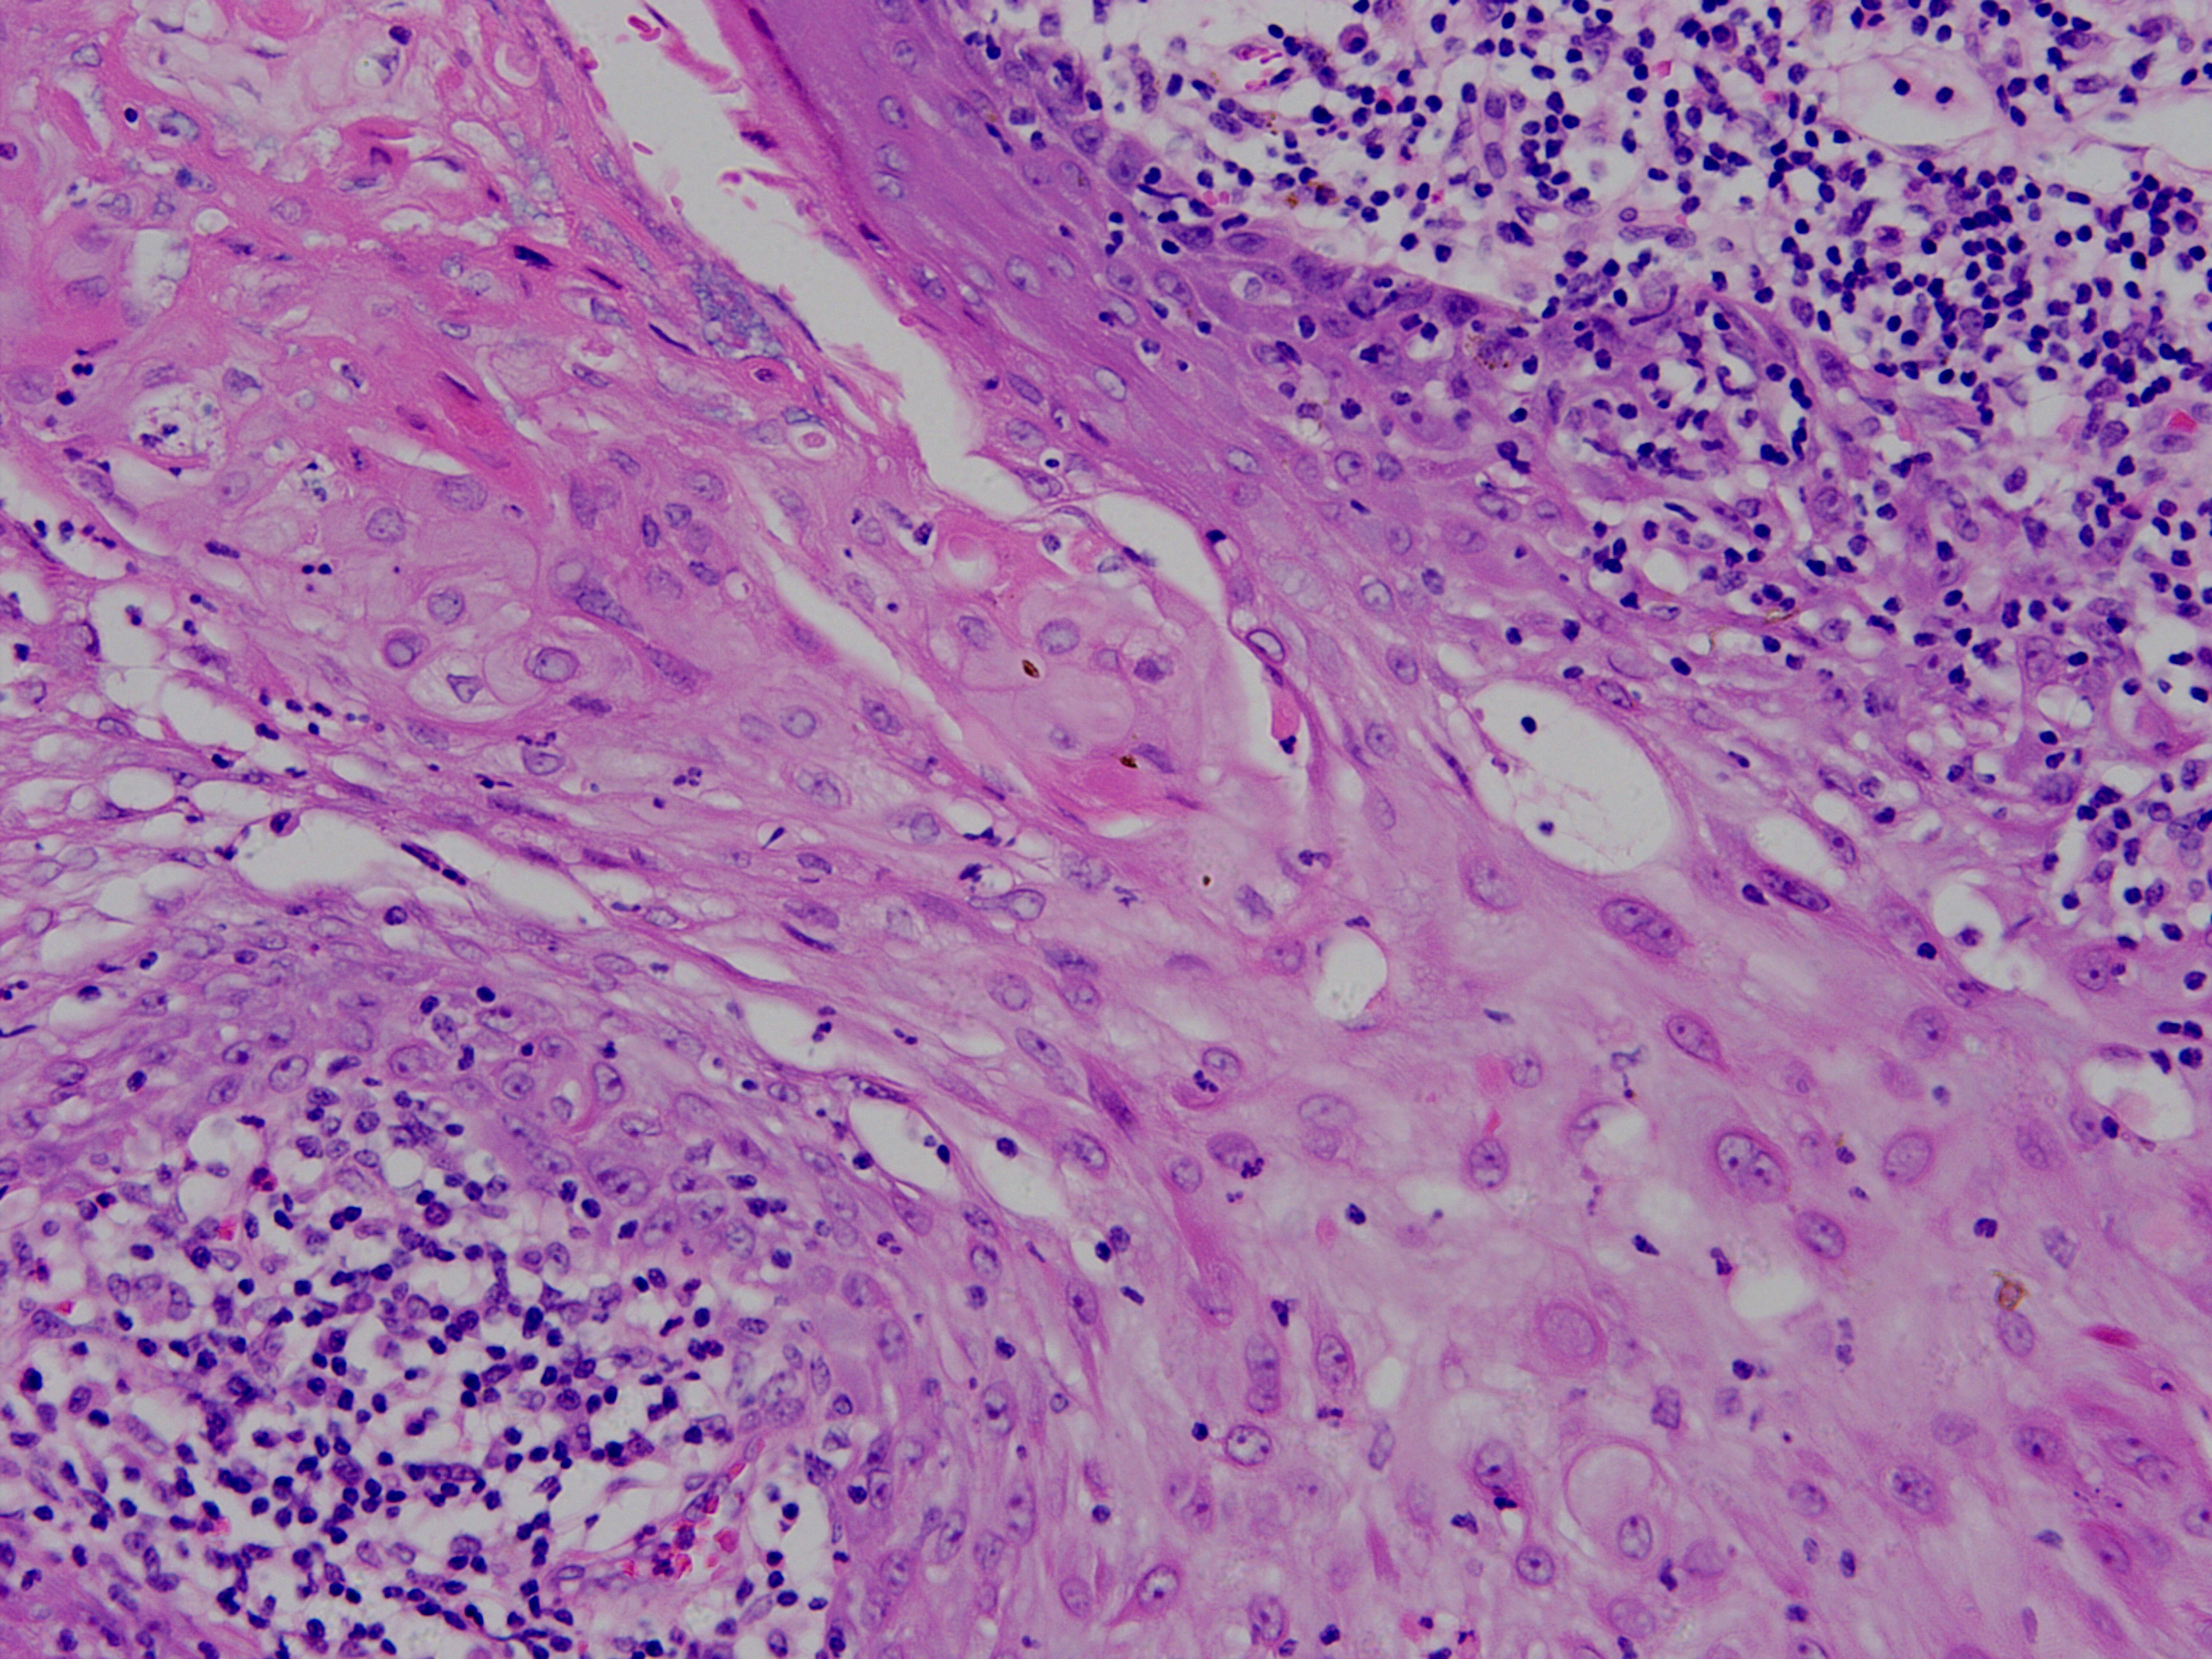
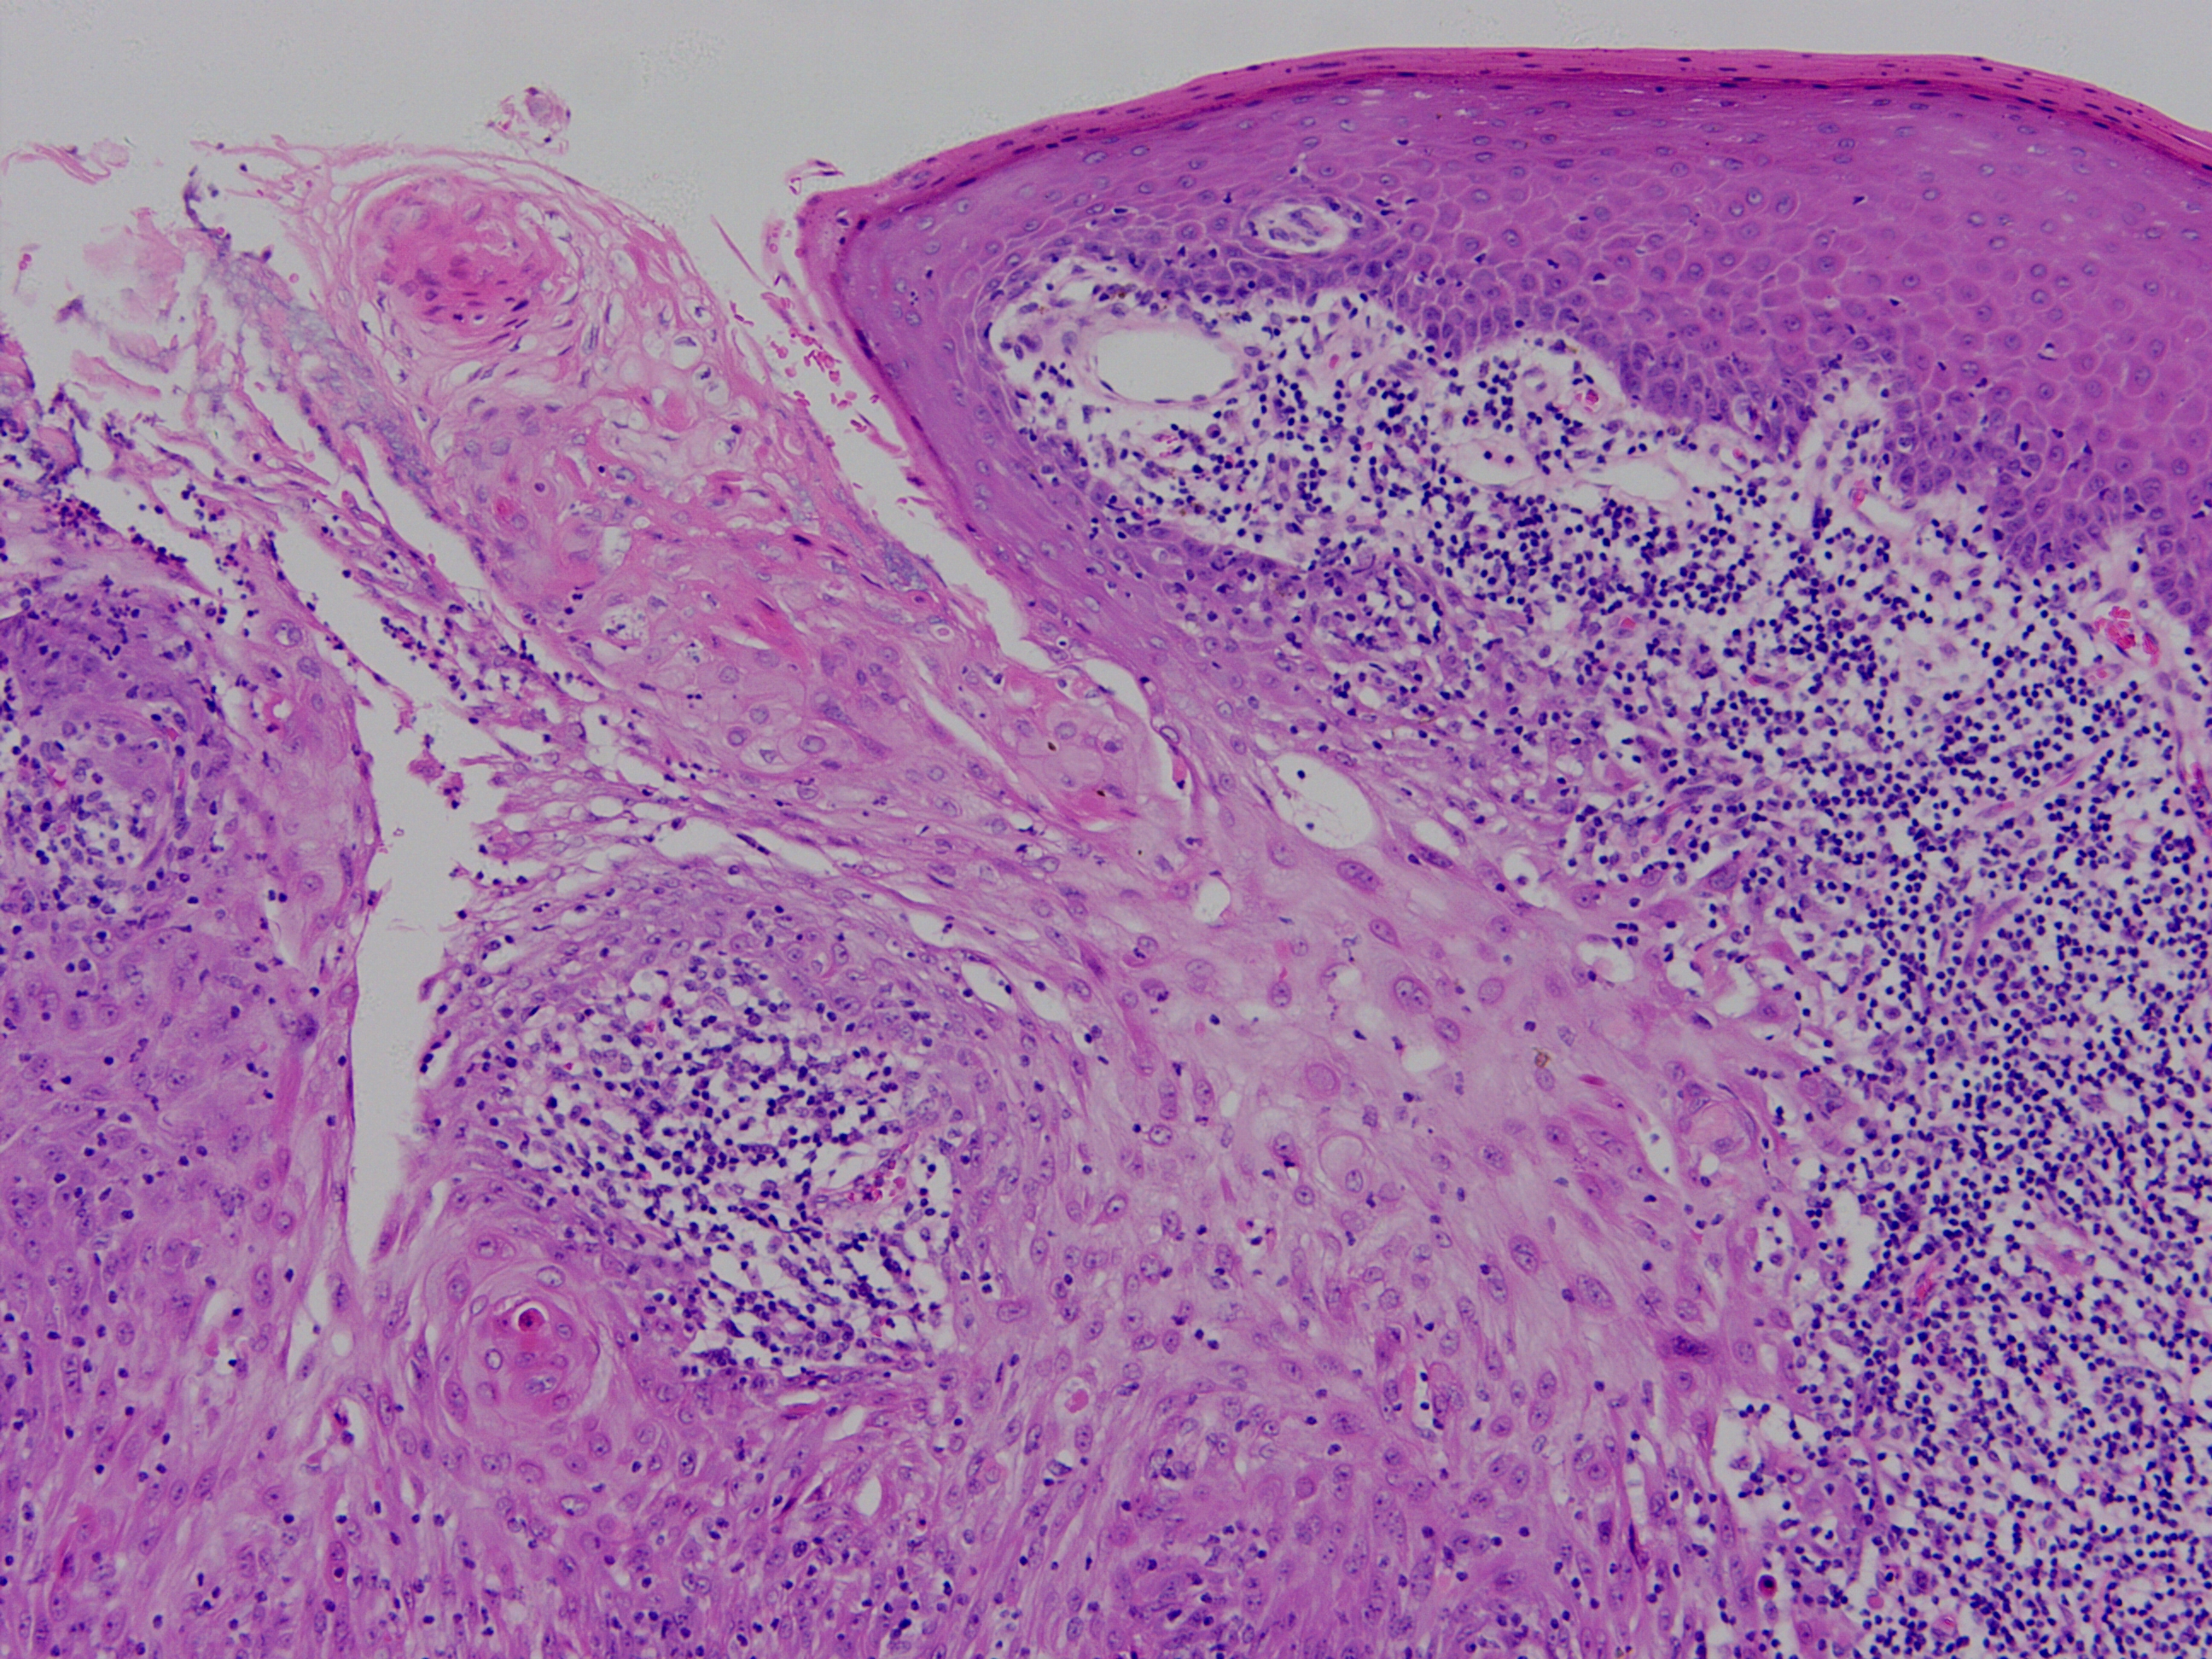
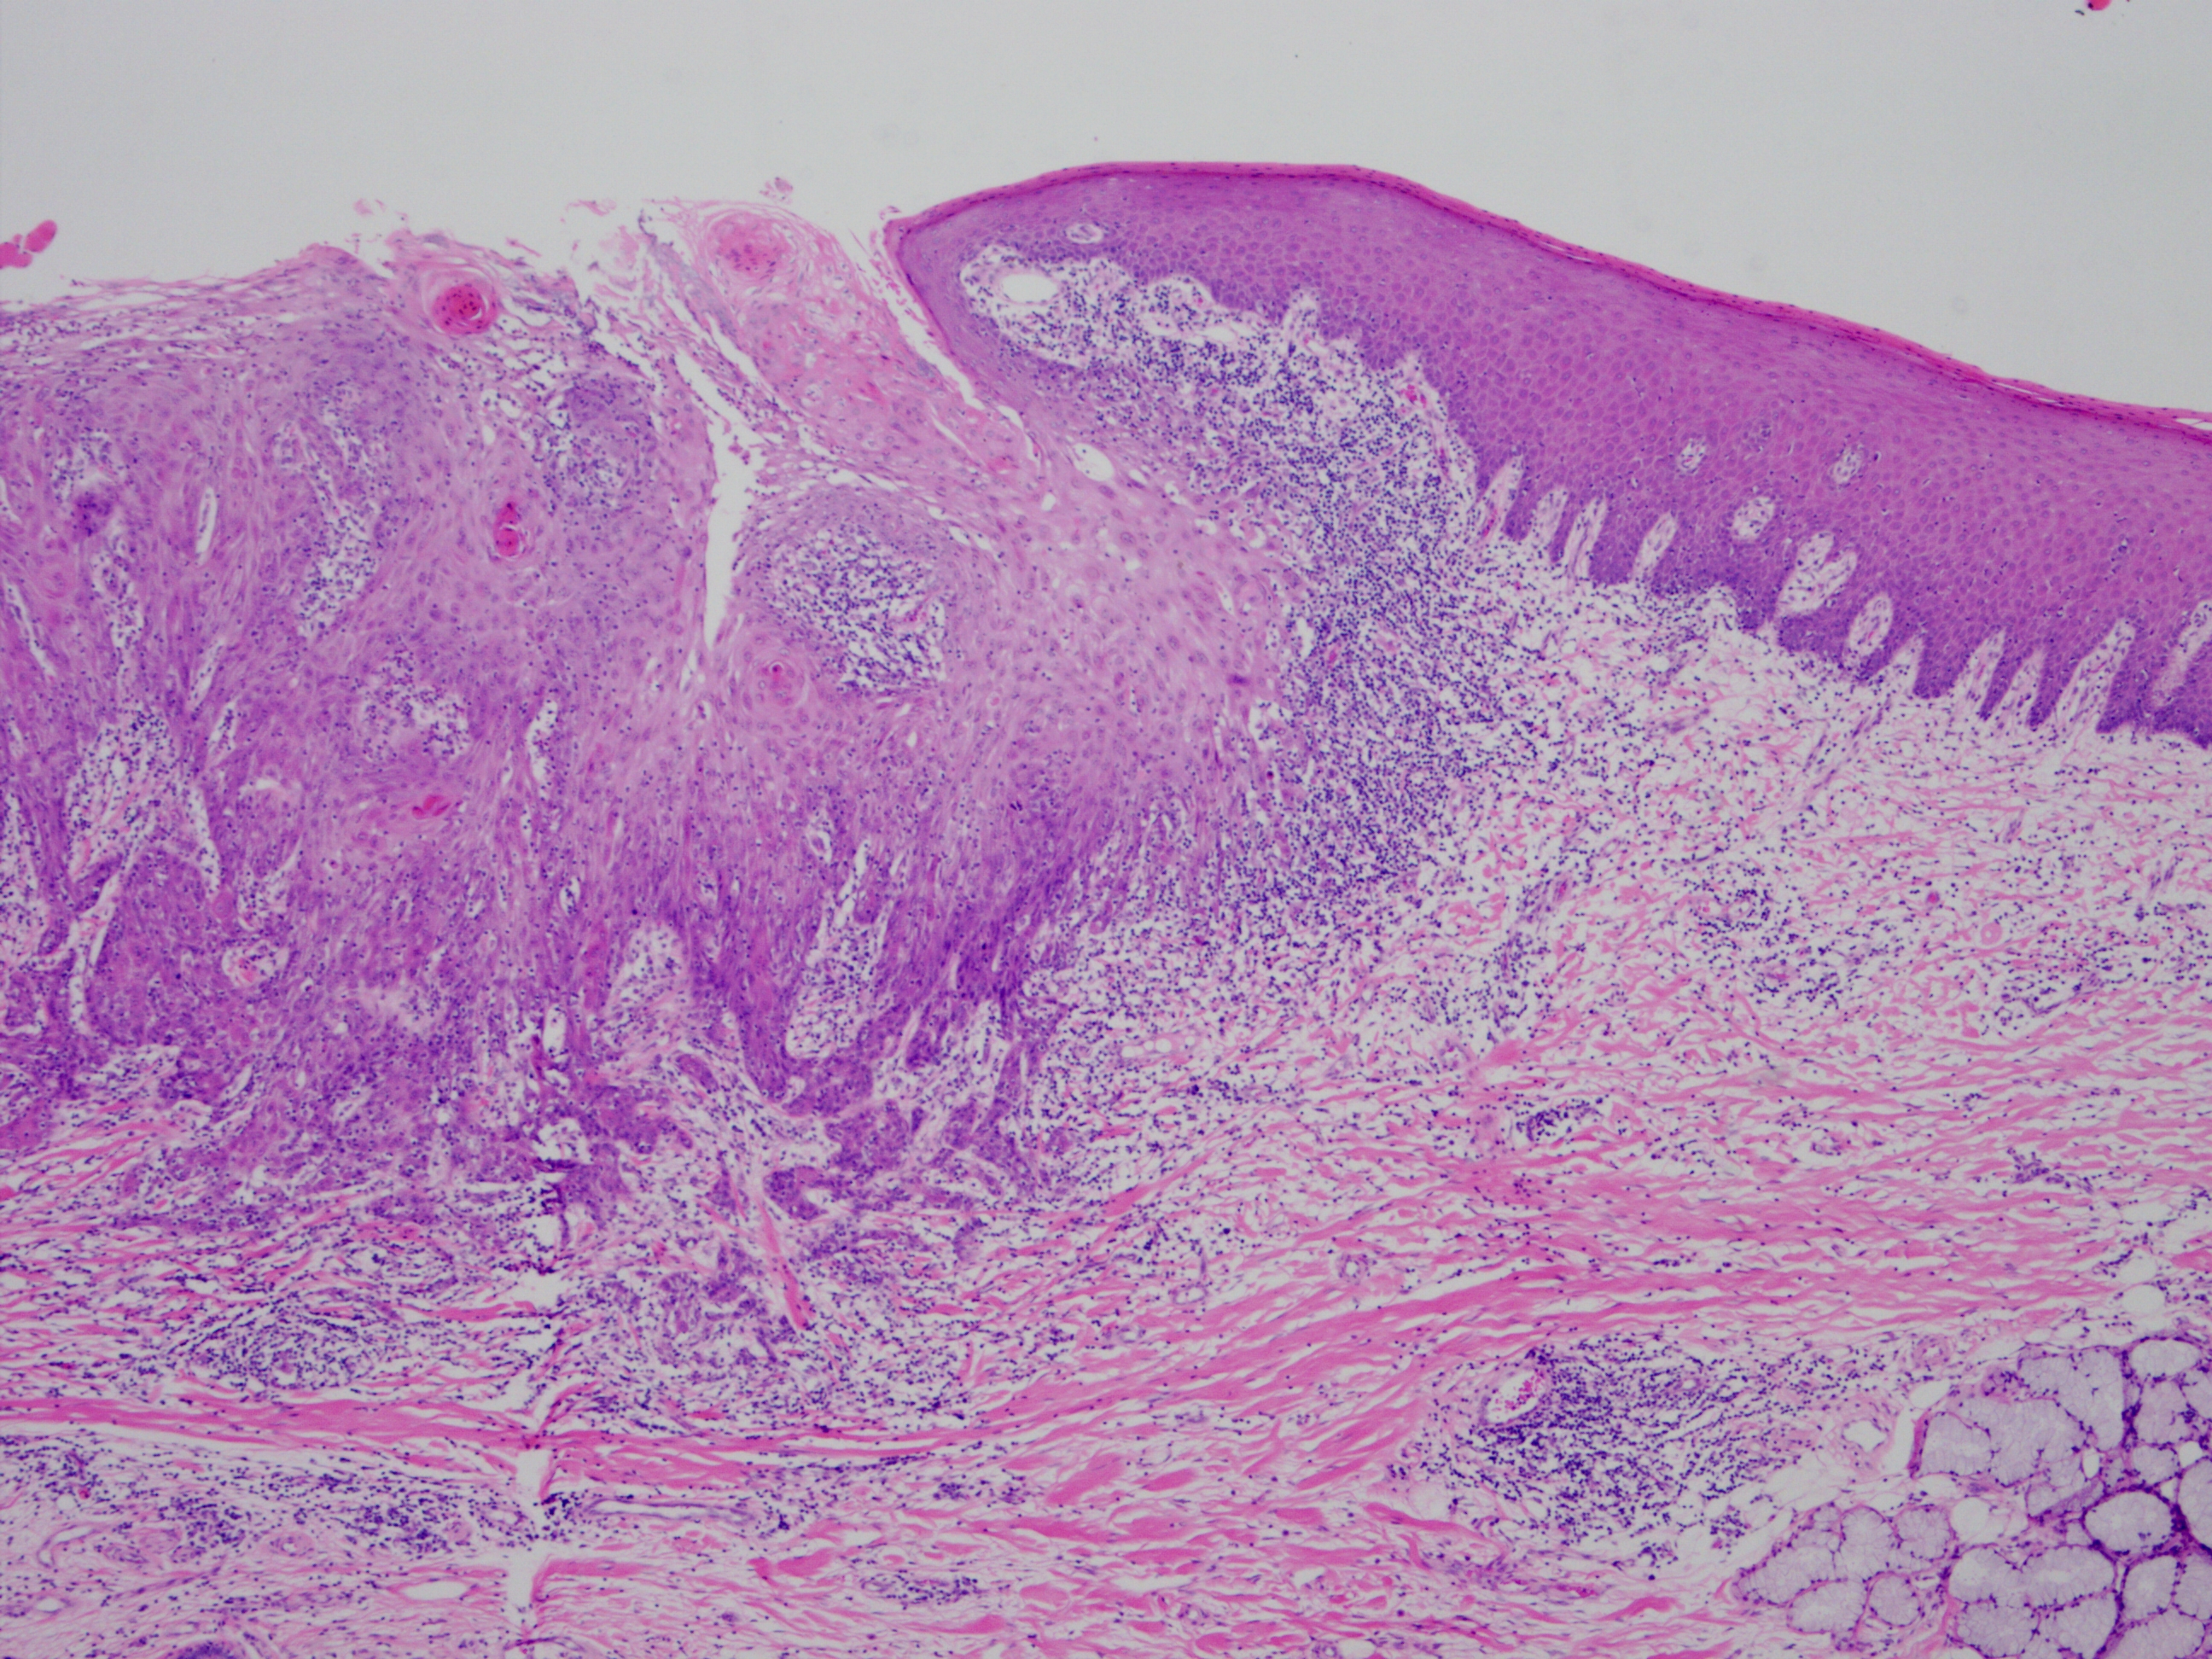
Hematoxylin and eosin section from the gingiva or jaw, with the lesion photographed through the microscope using 20x, 10x and 4x objectives, in that order.
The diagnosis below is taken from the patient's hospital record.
The recorded diagnosis is oral squamous cell carcinoma.